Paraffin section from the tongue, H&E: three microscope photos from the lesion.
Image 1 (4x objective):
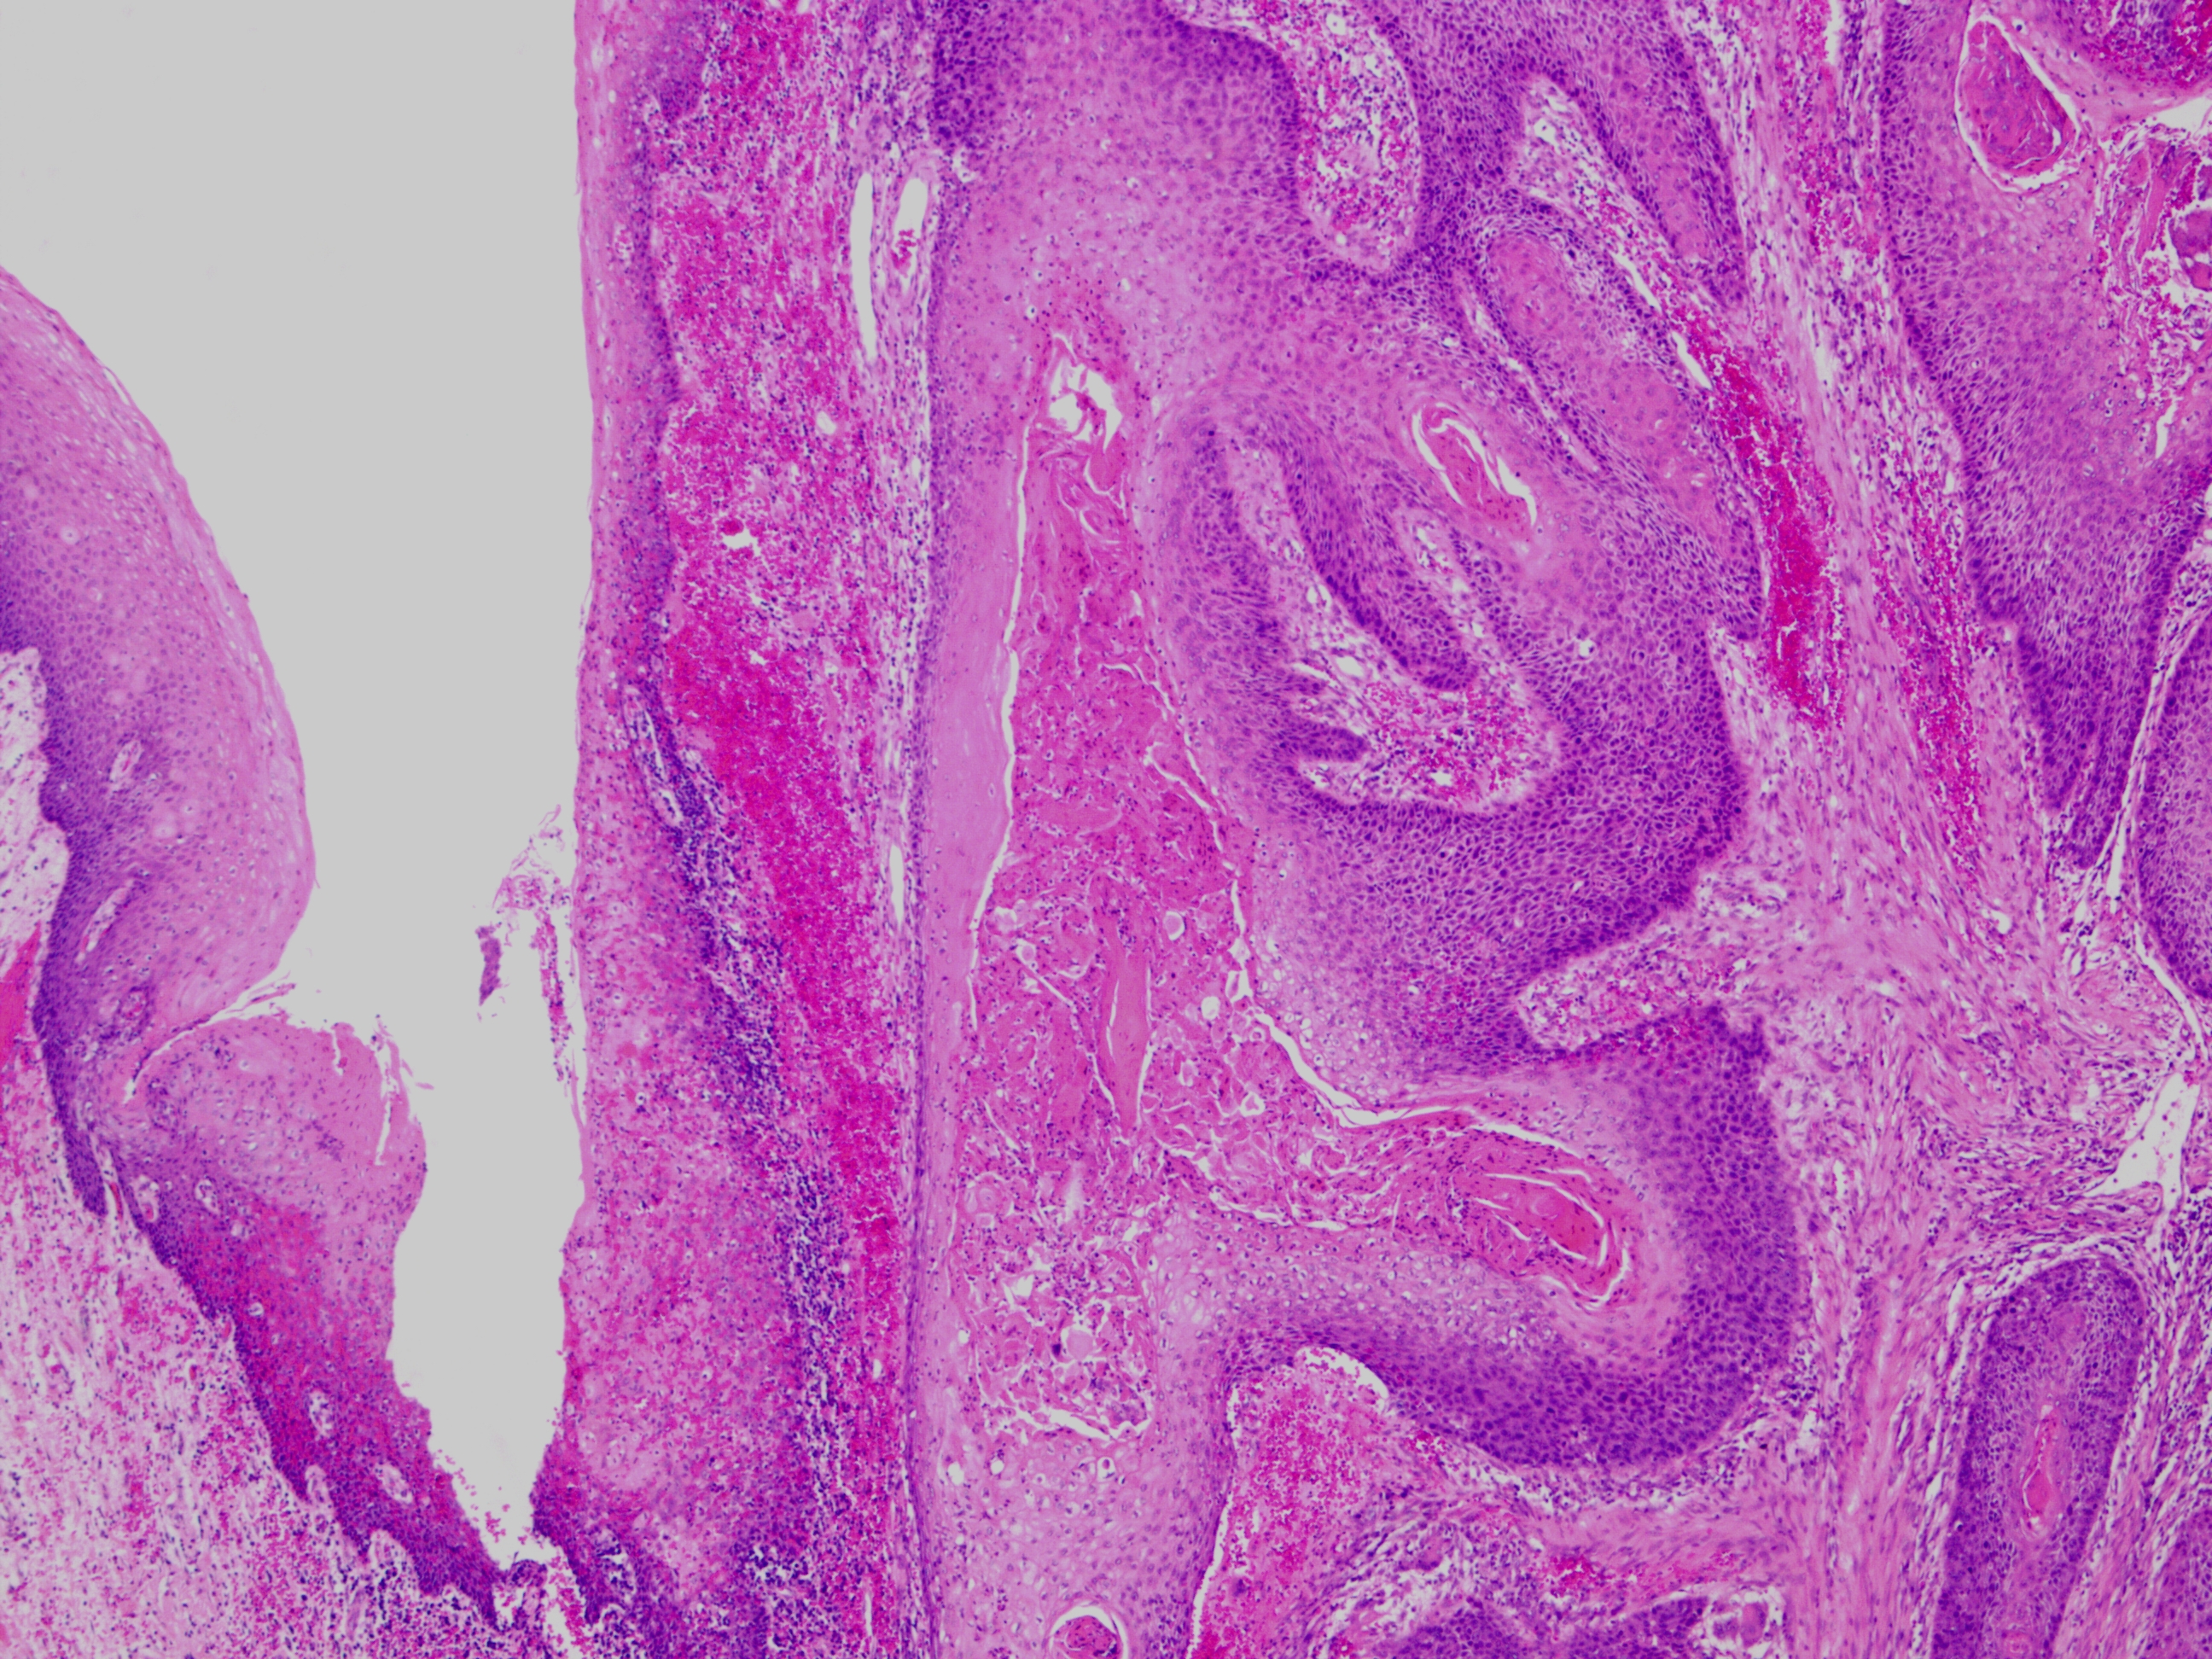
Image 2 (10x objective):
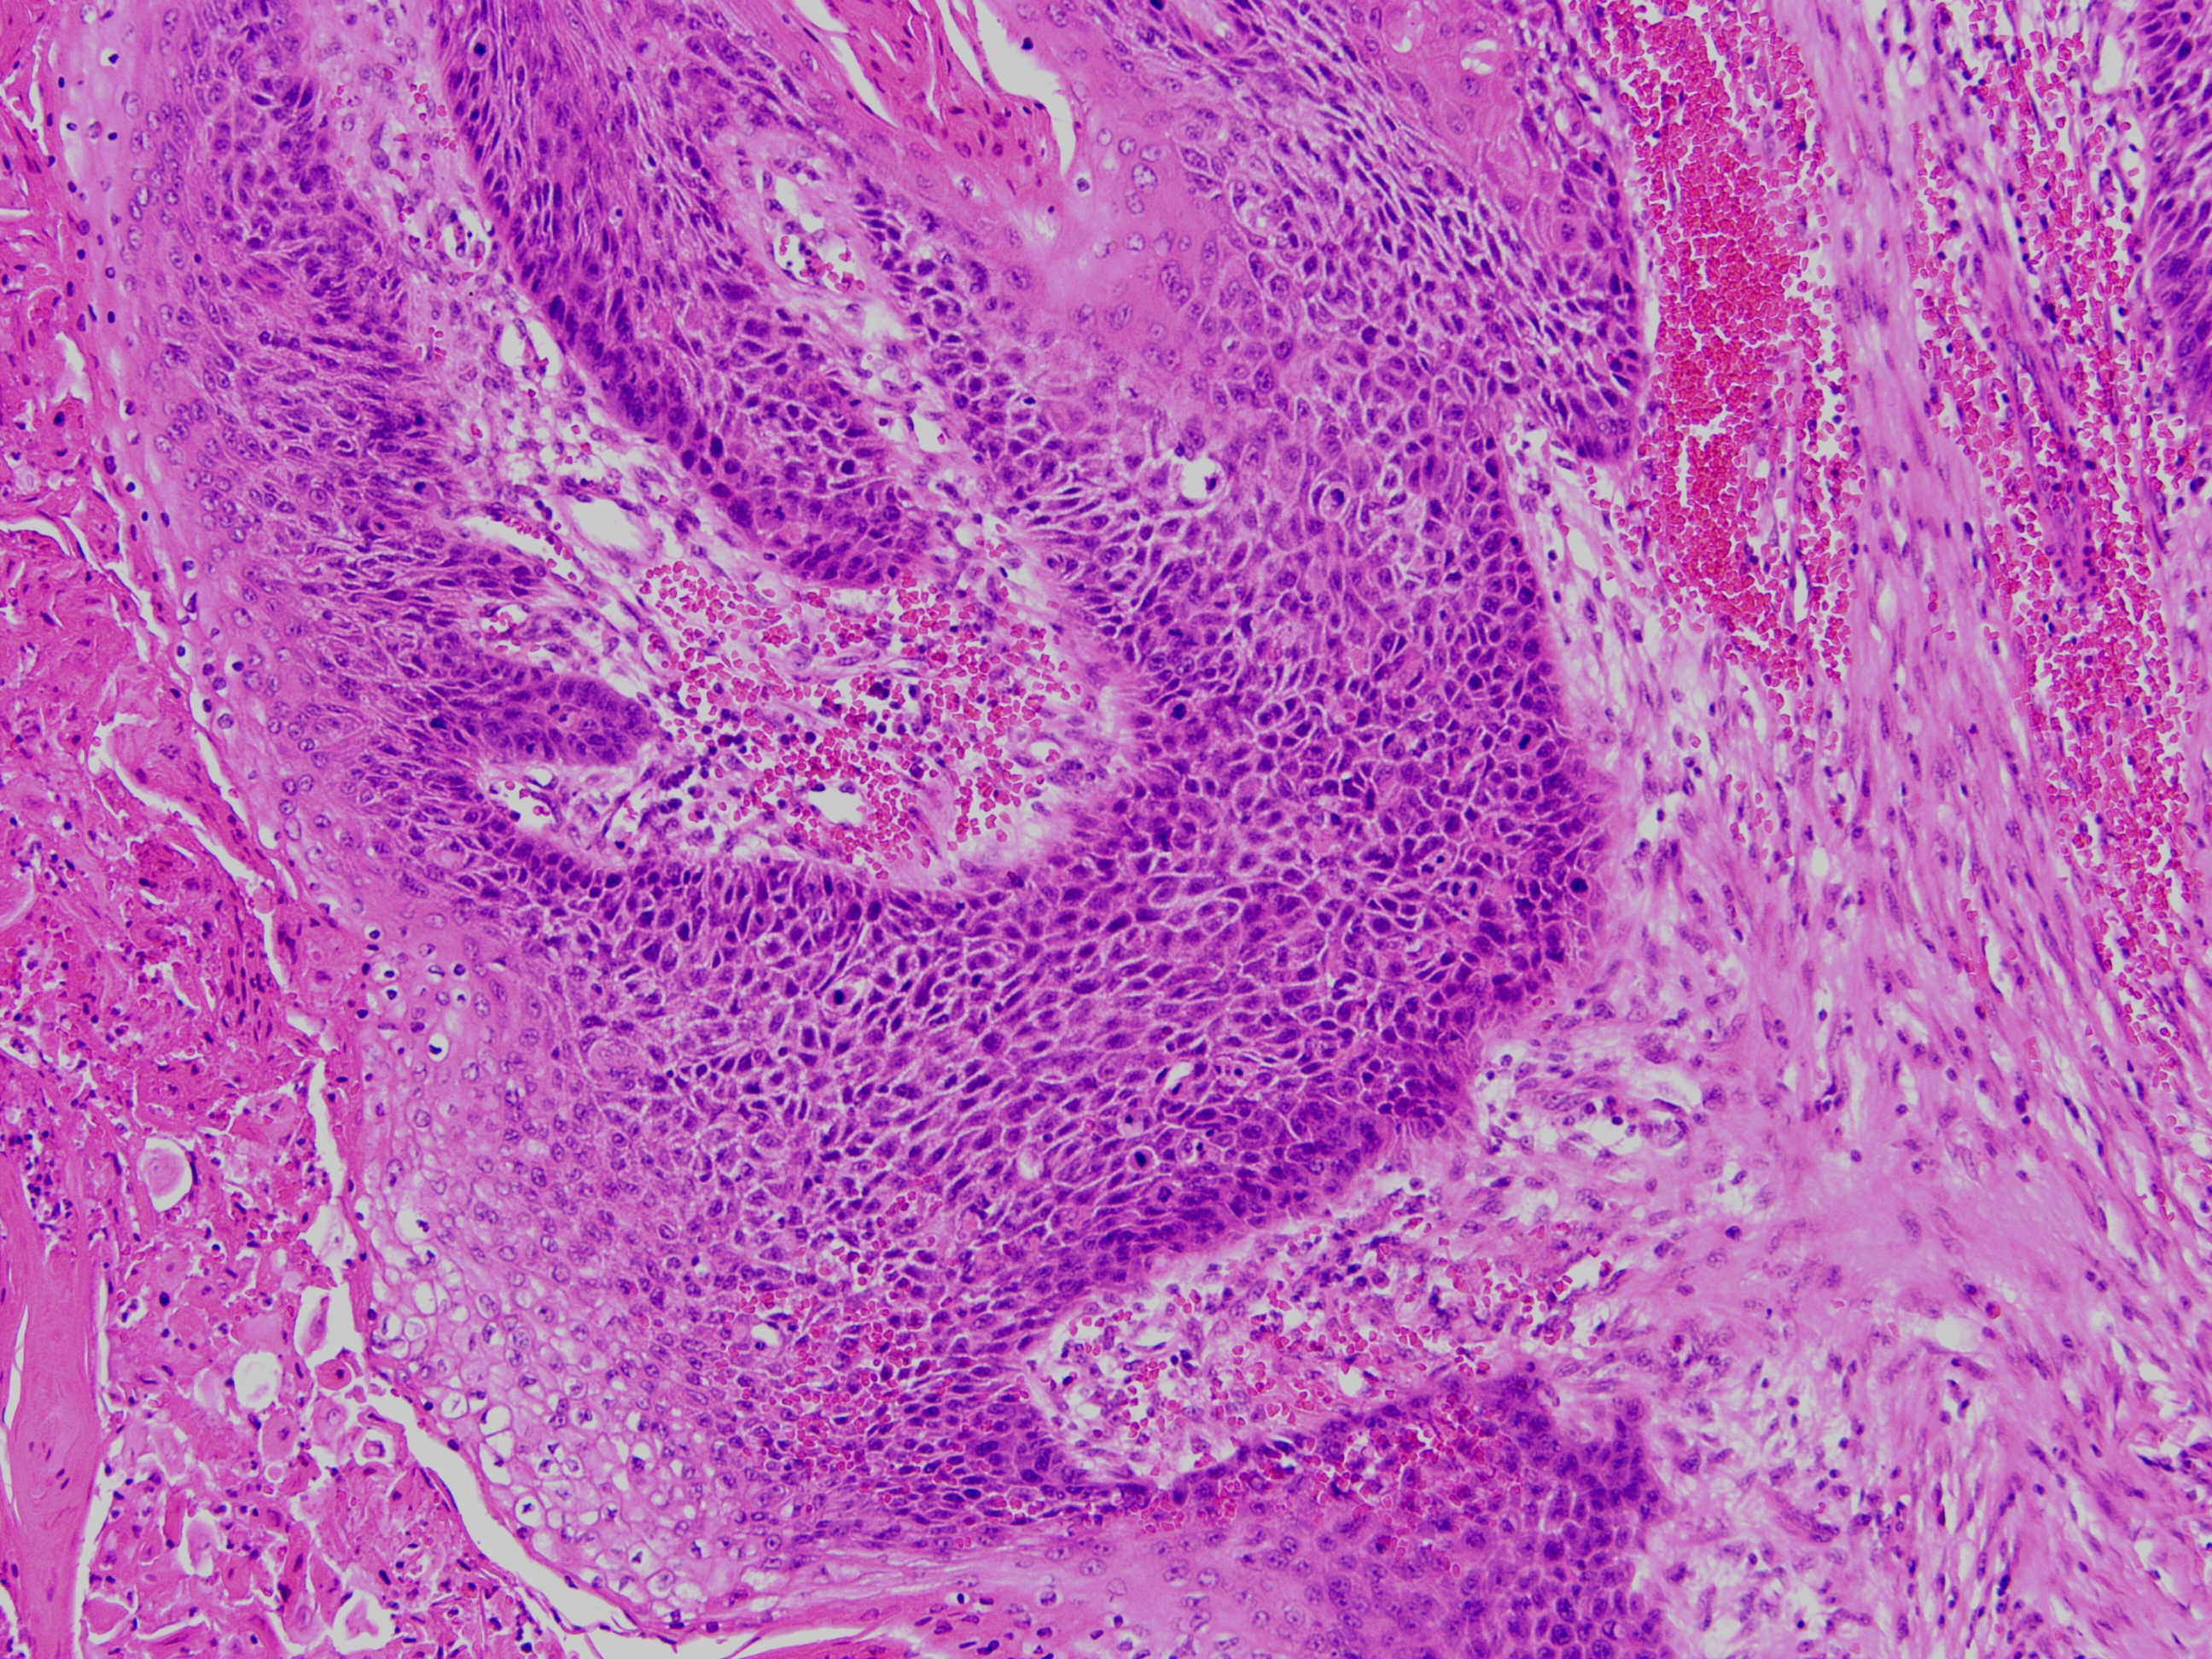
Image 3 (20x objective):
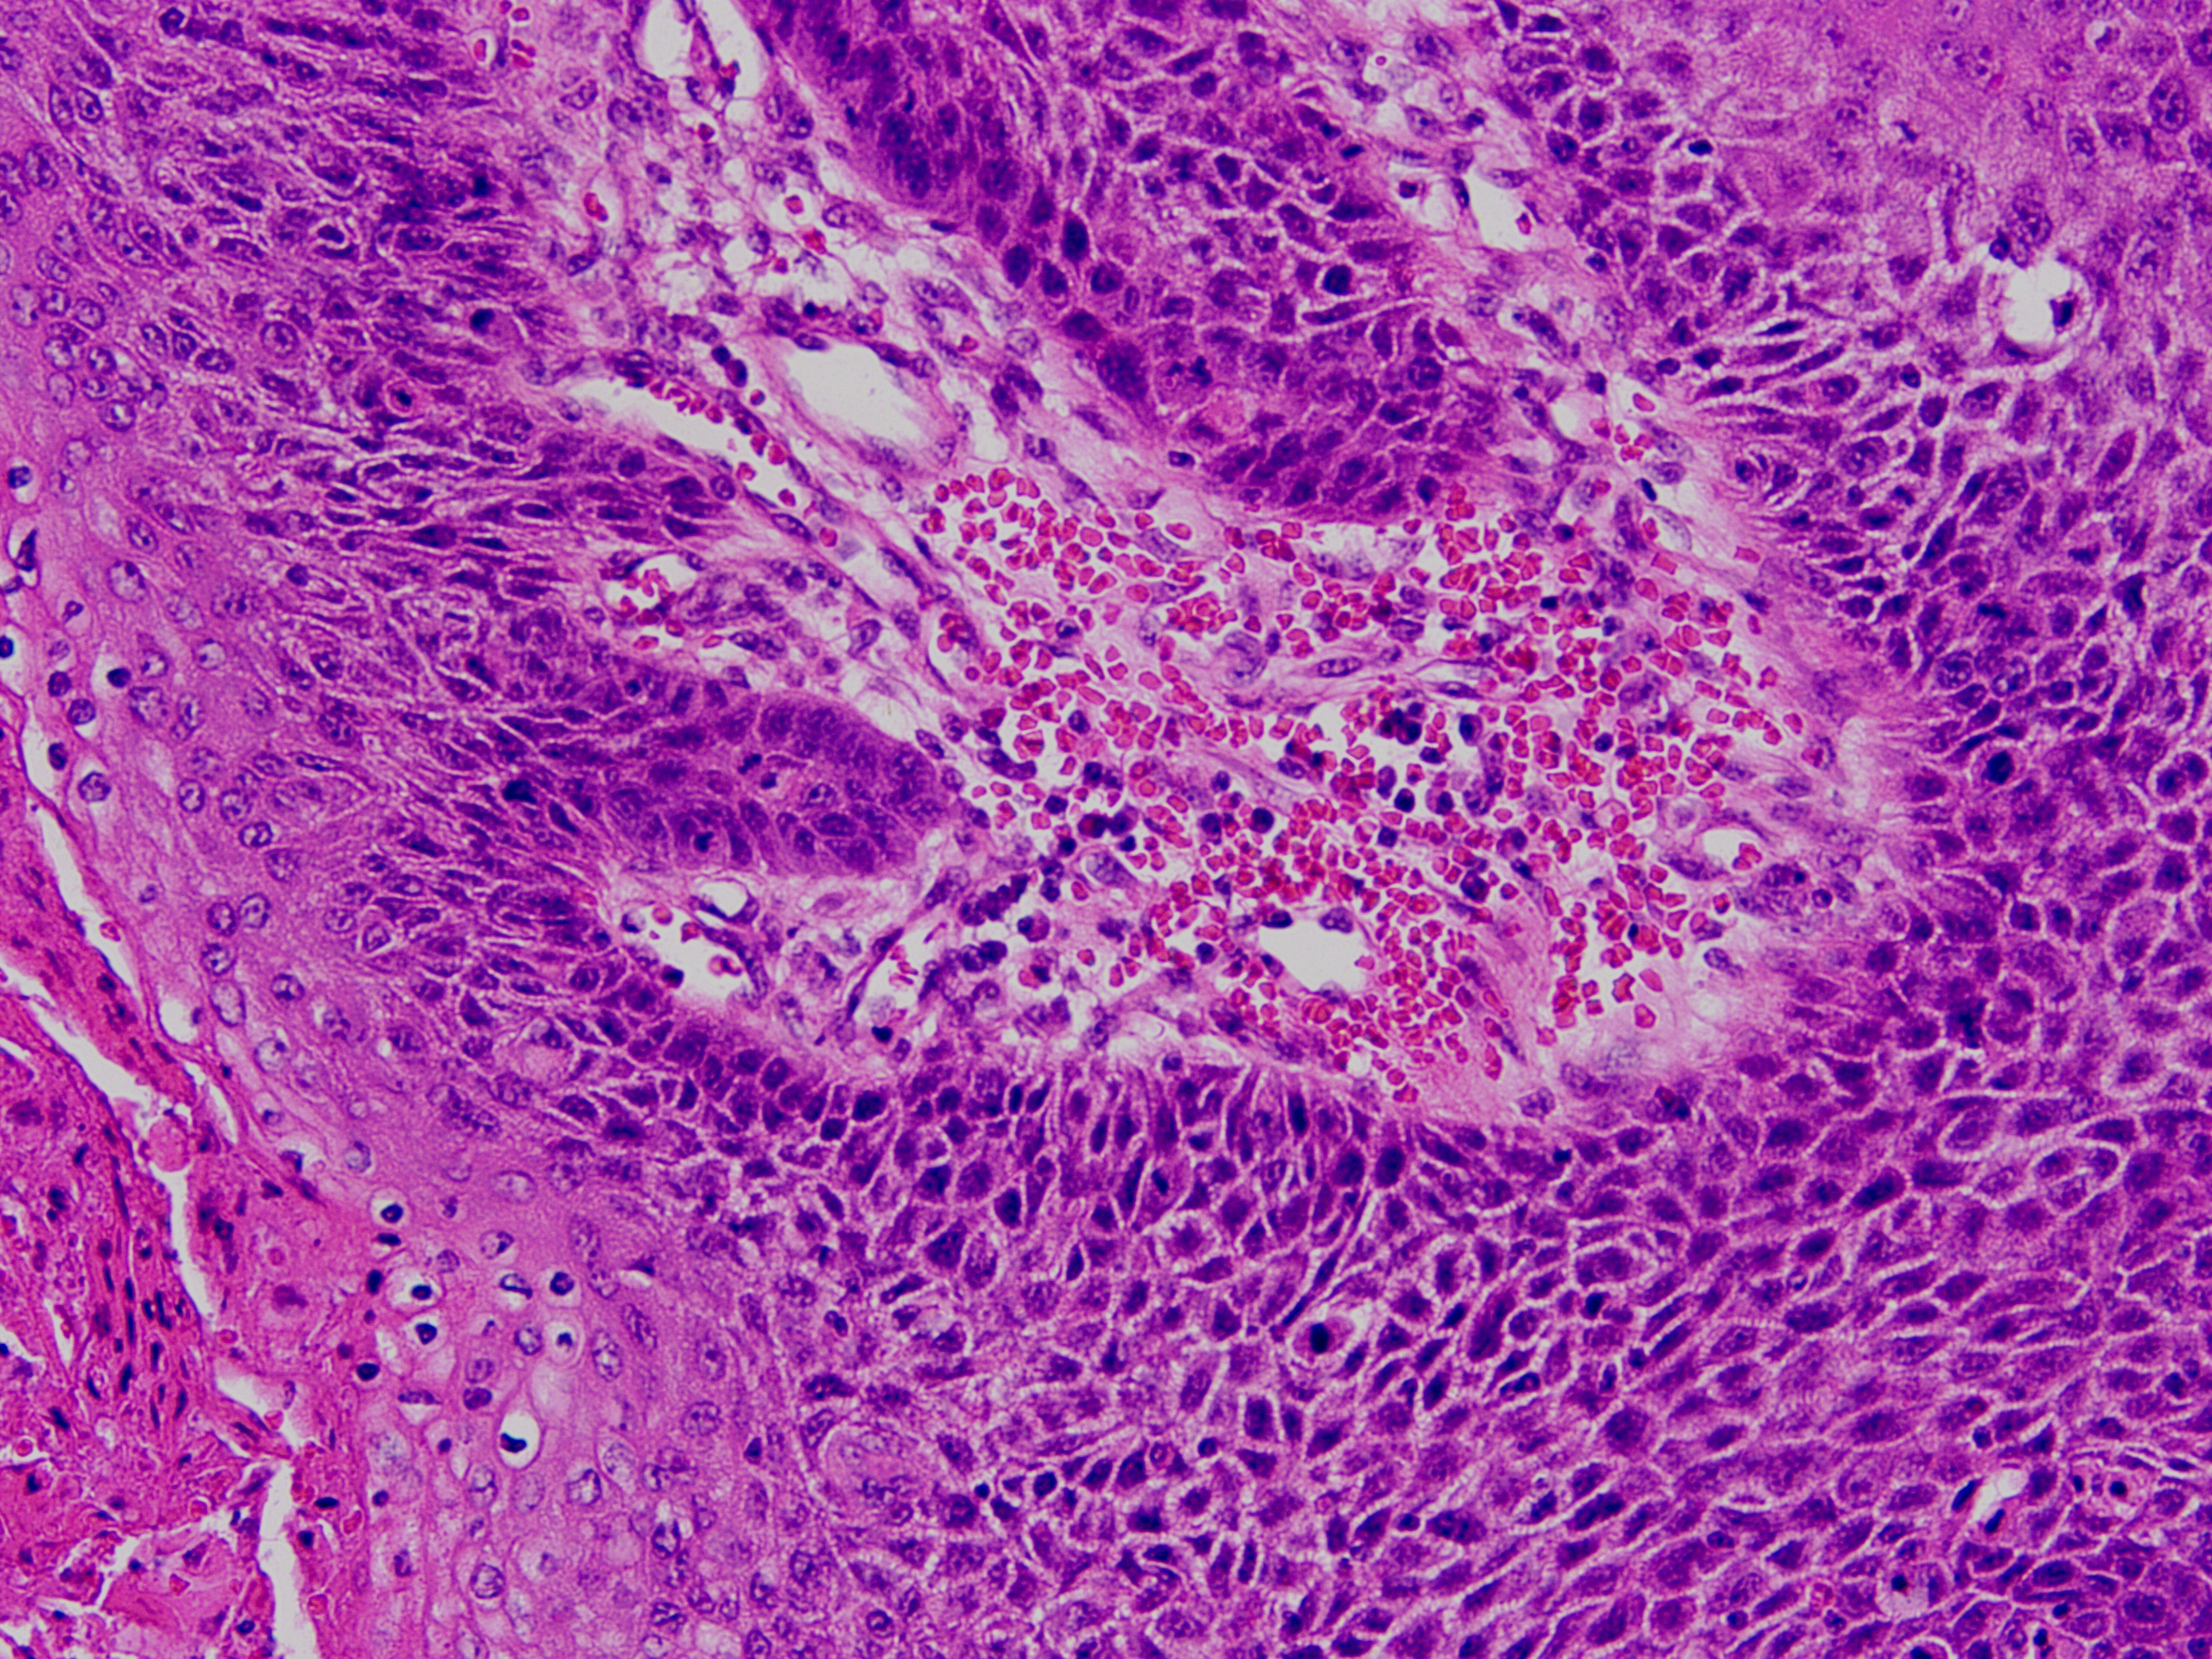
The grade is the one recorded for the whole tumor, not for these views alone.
Diagnosis: squamous cell carcinoma
Tumor differentiation: well differentiated